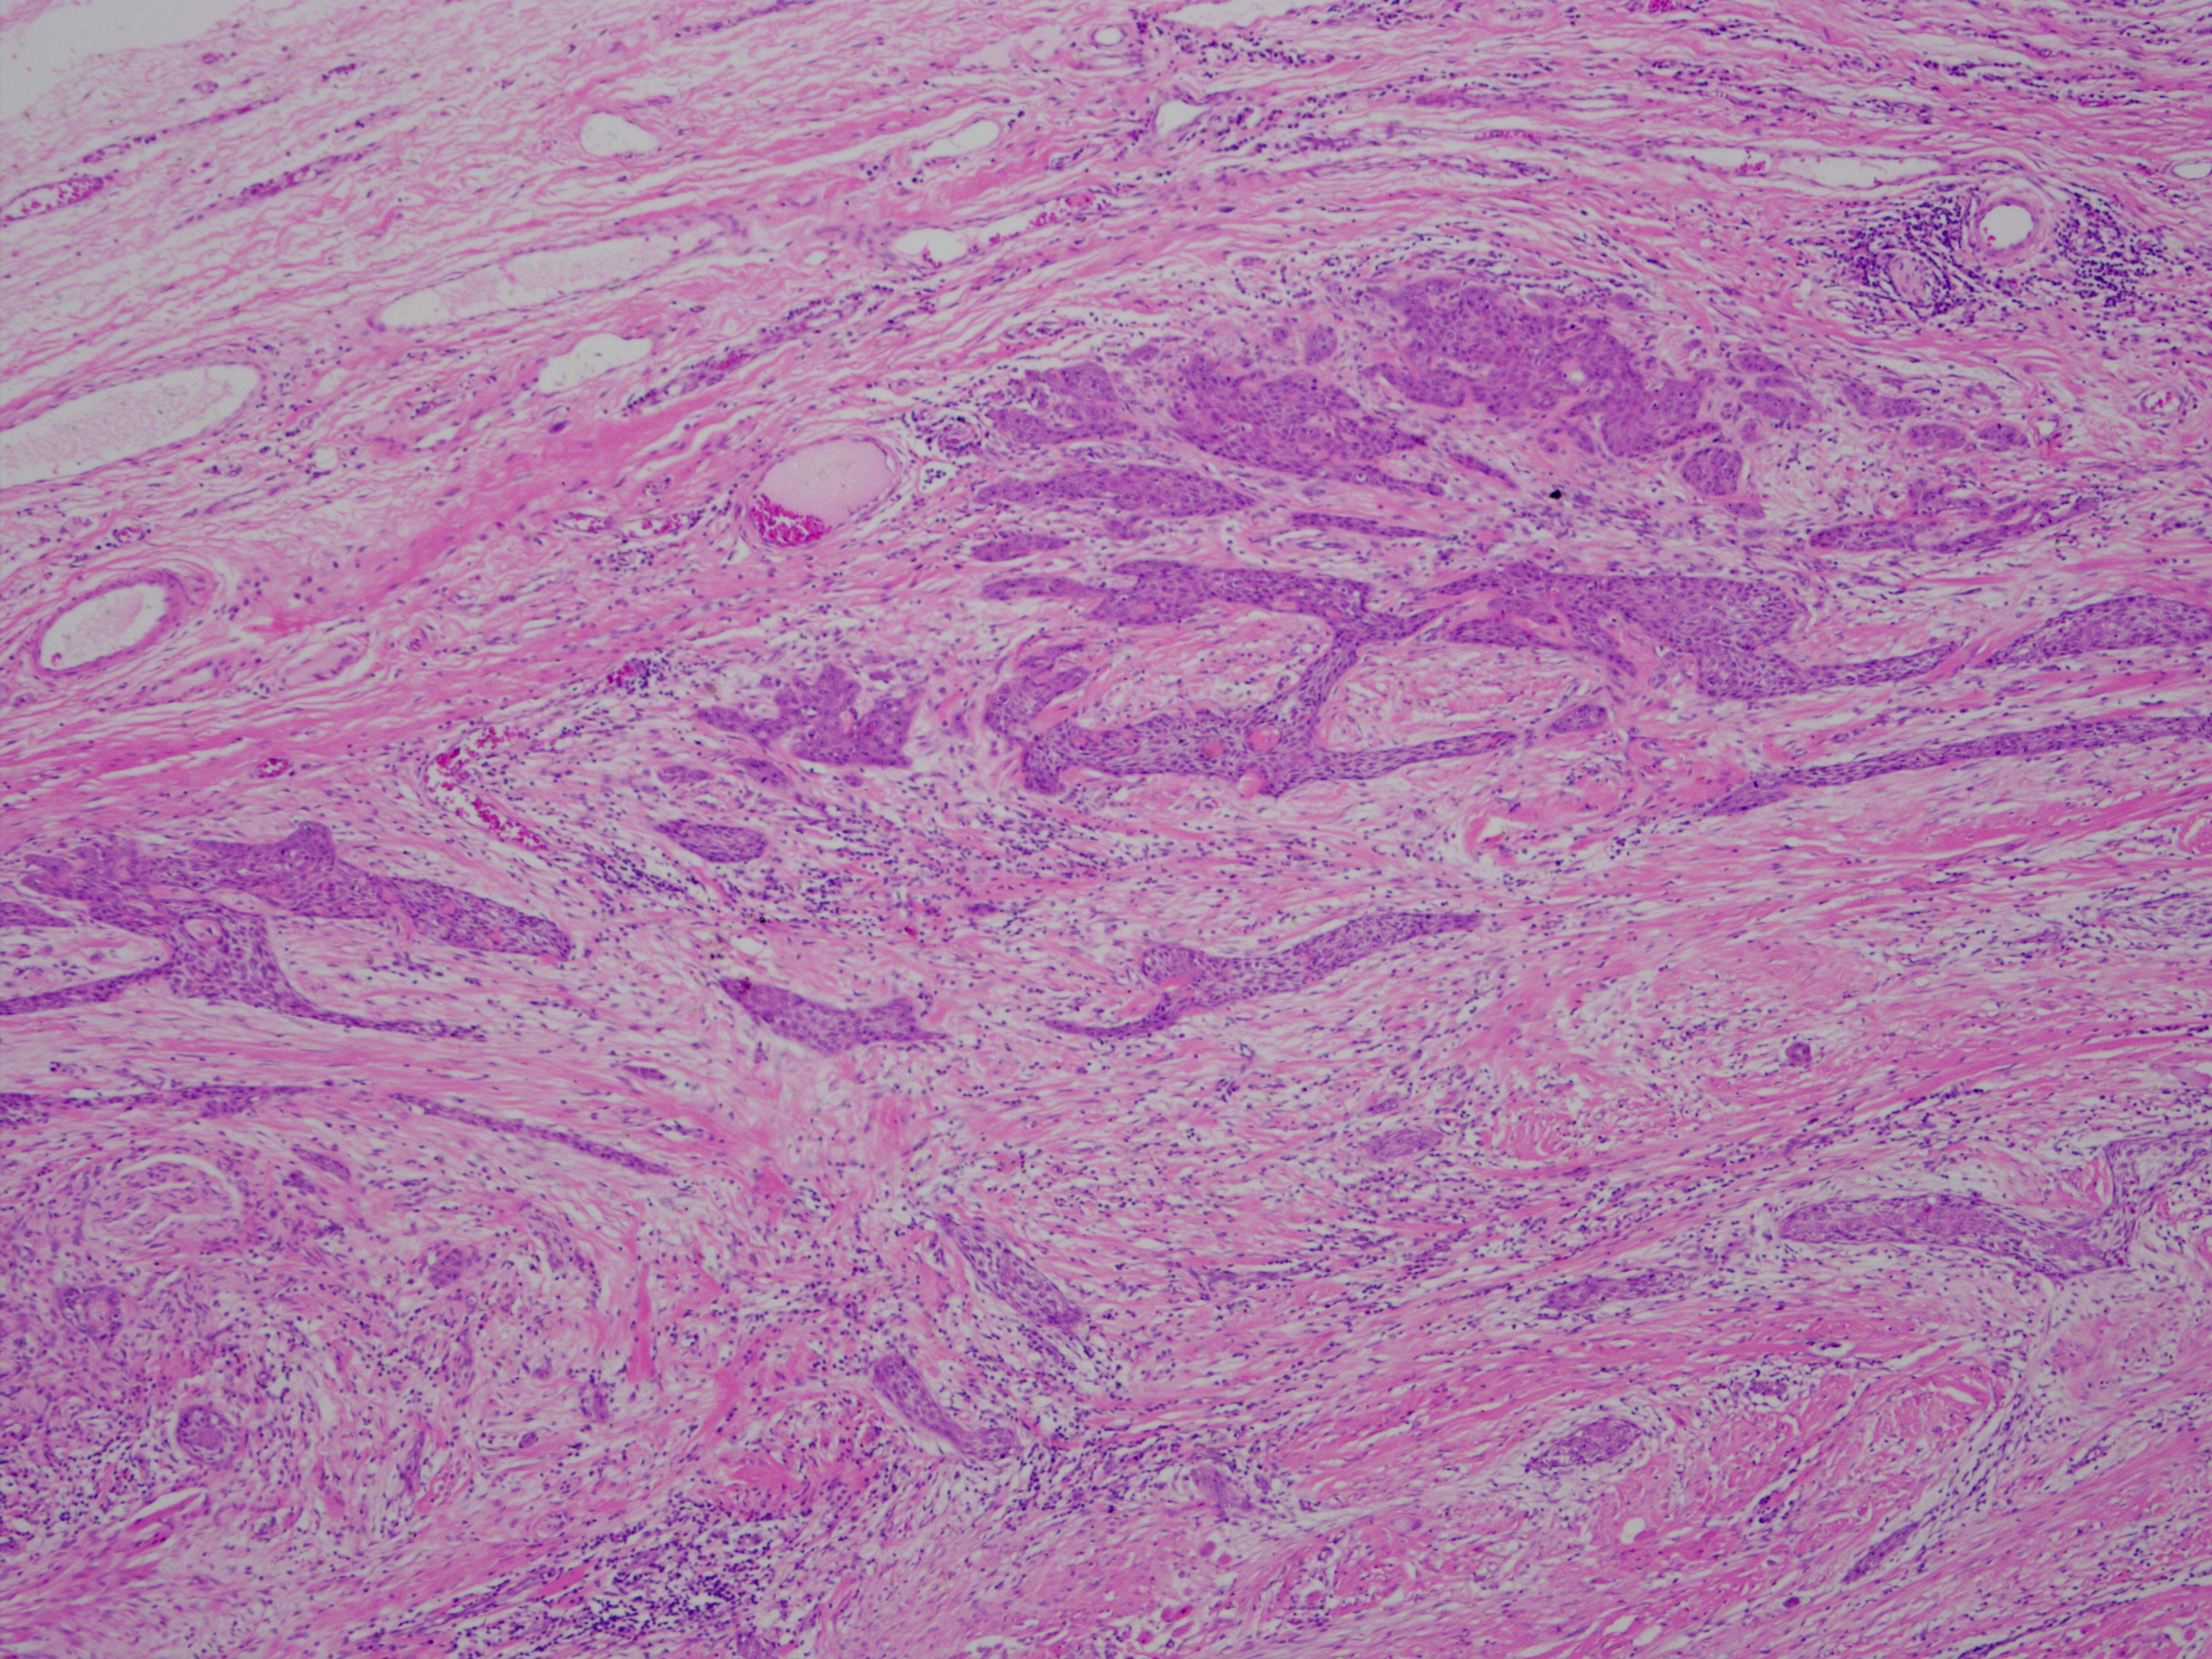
View 1: ×40.
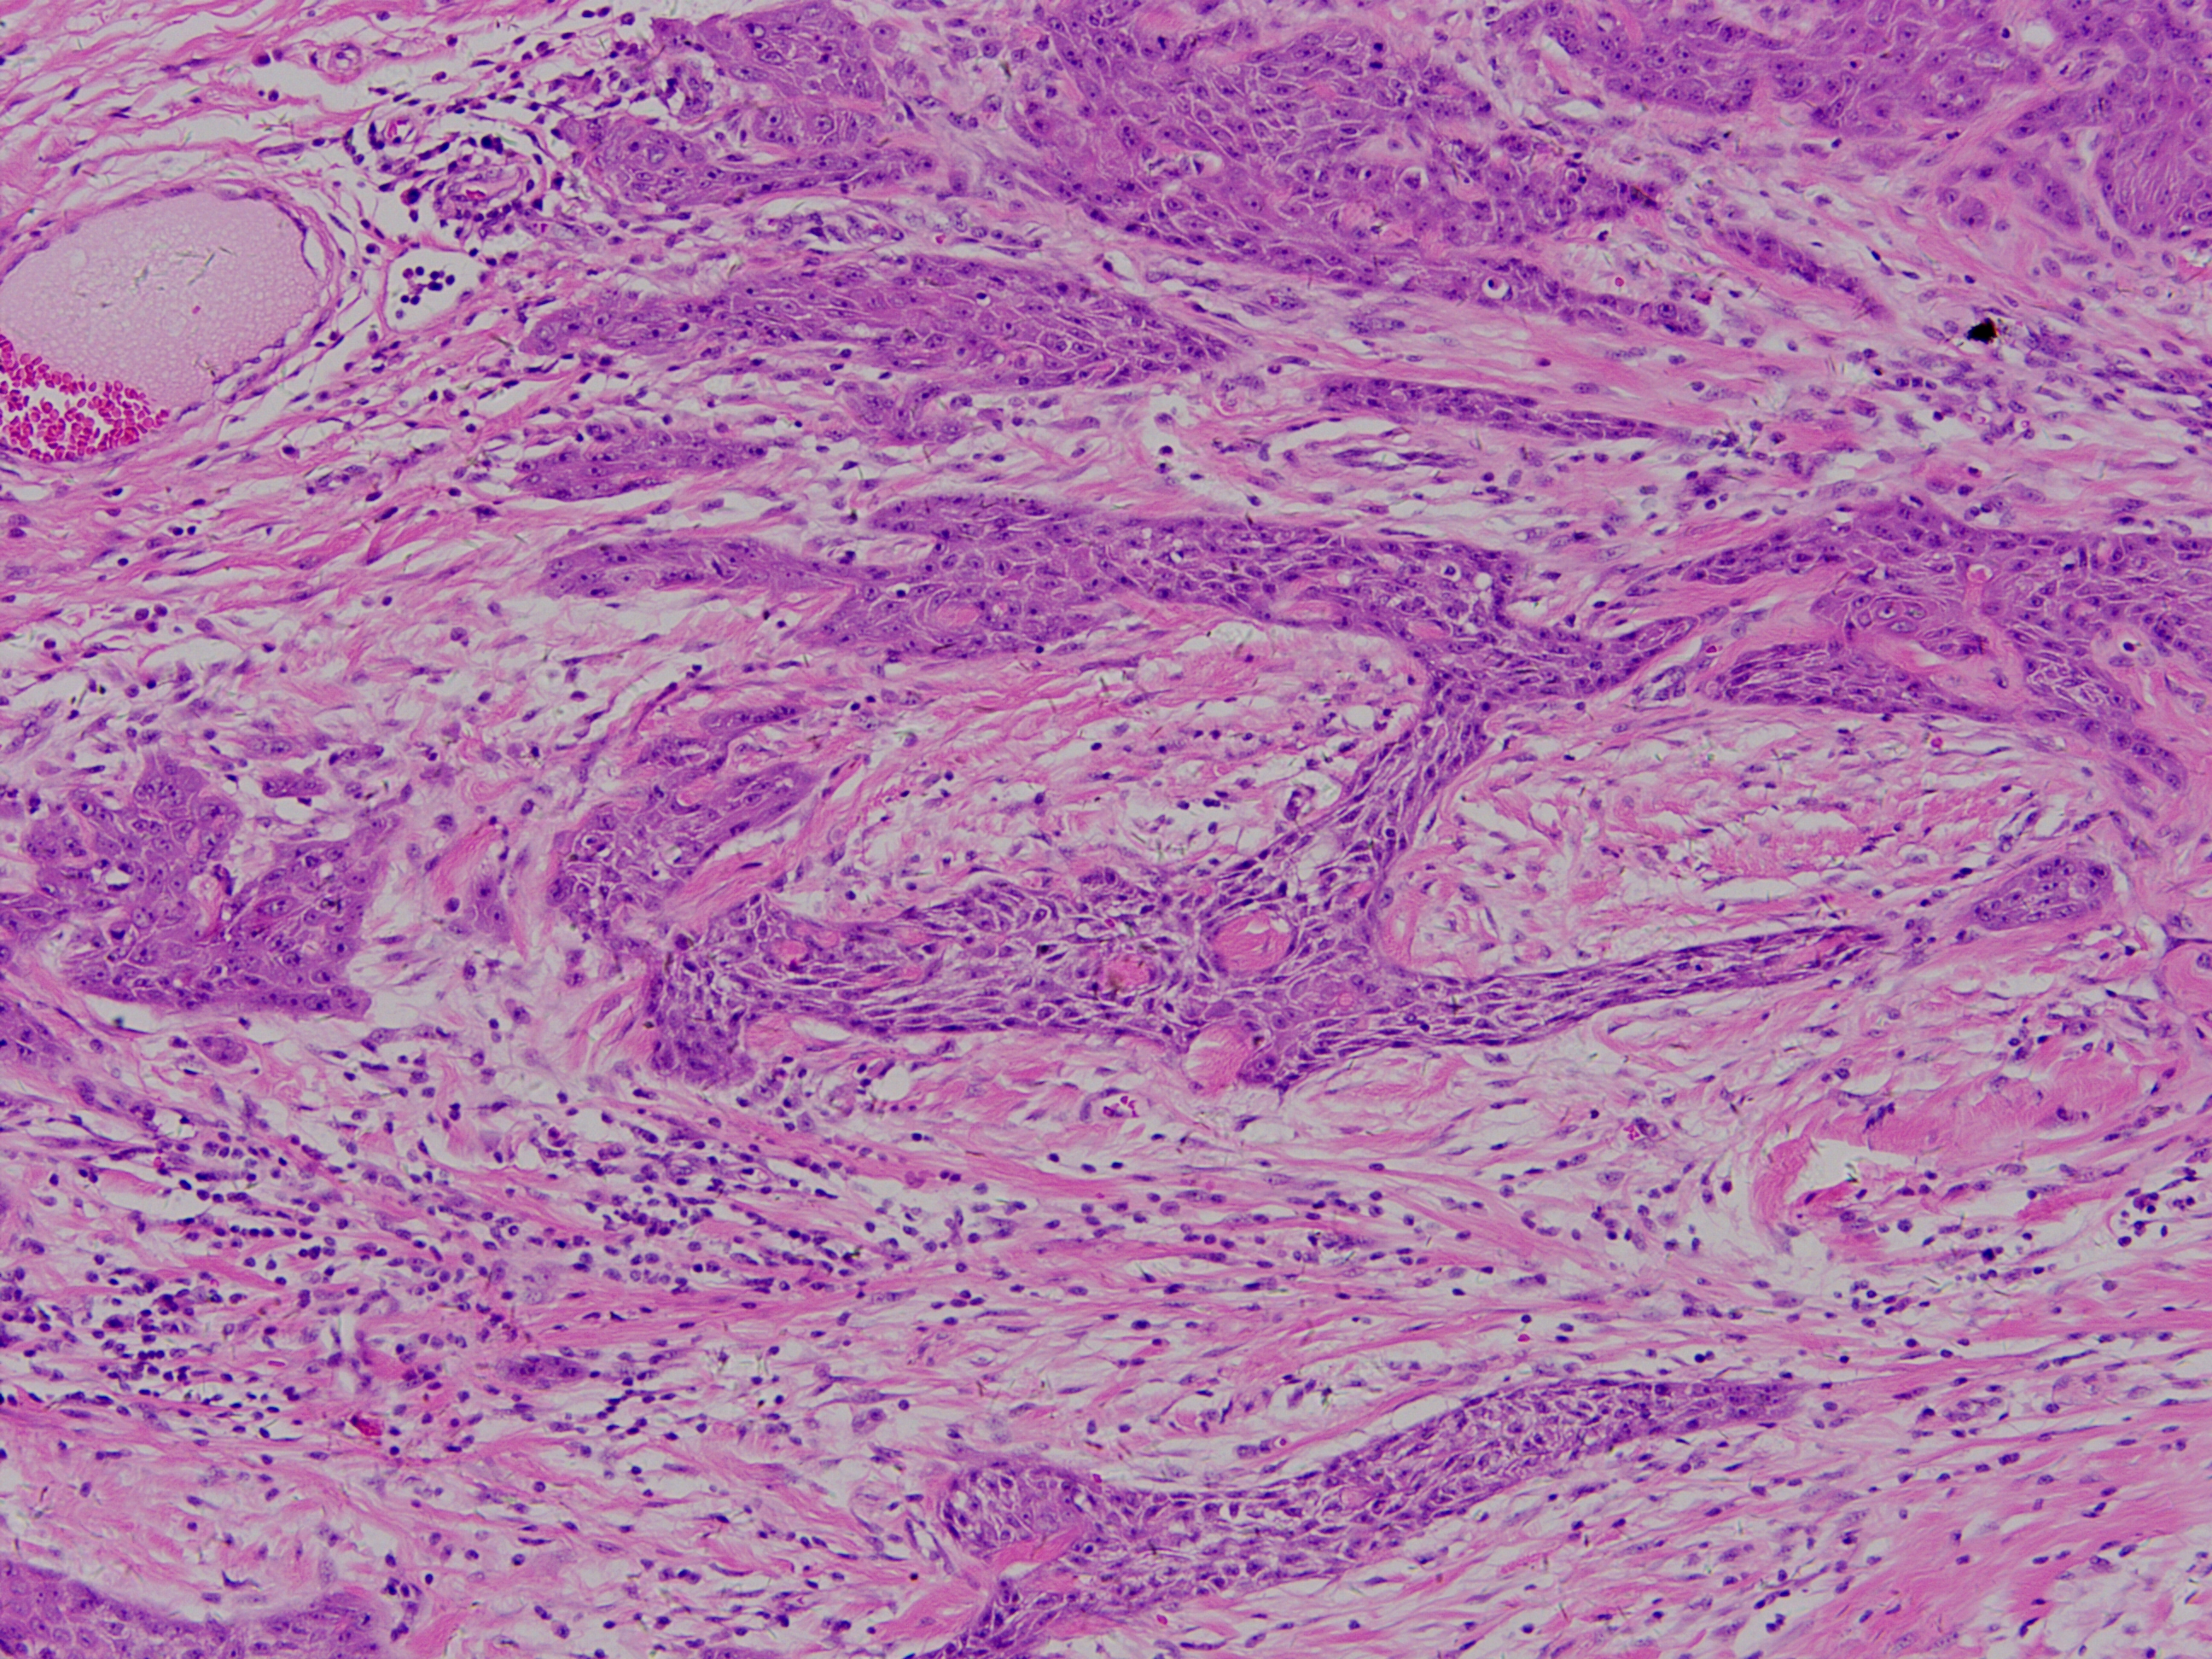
View 2: ×100.
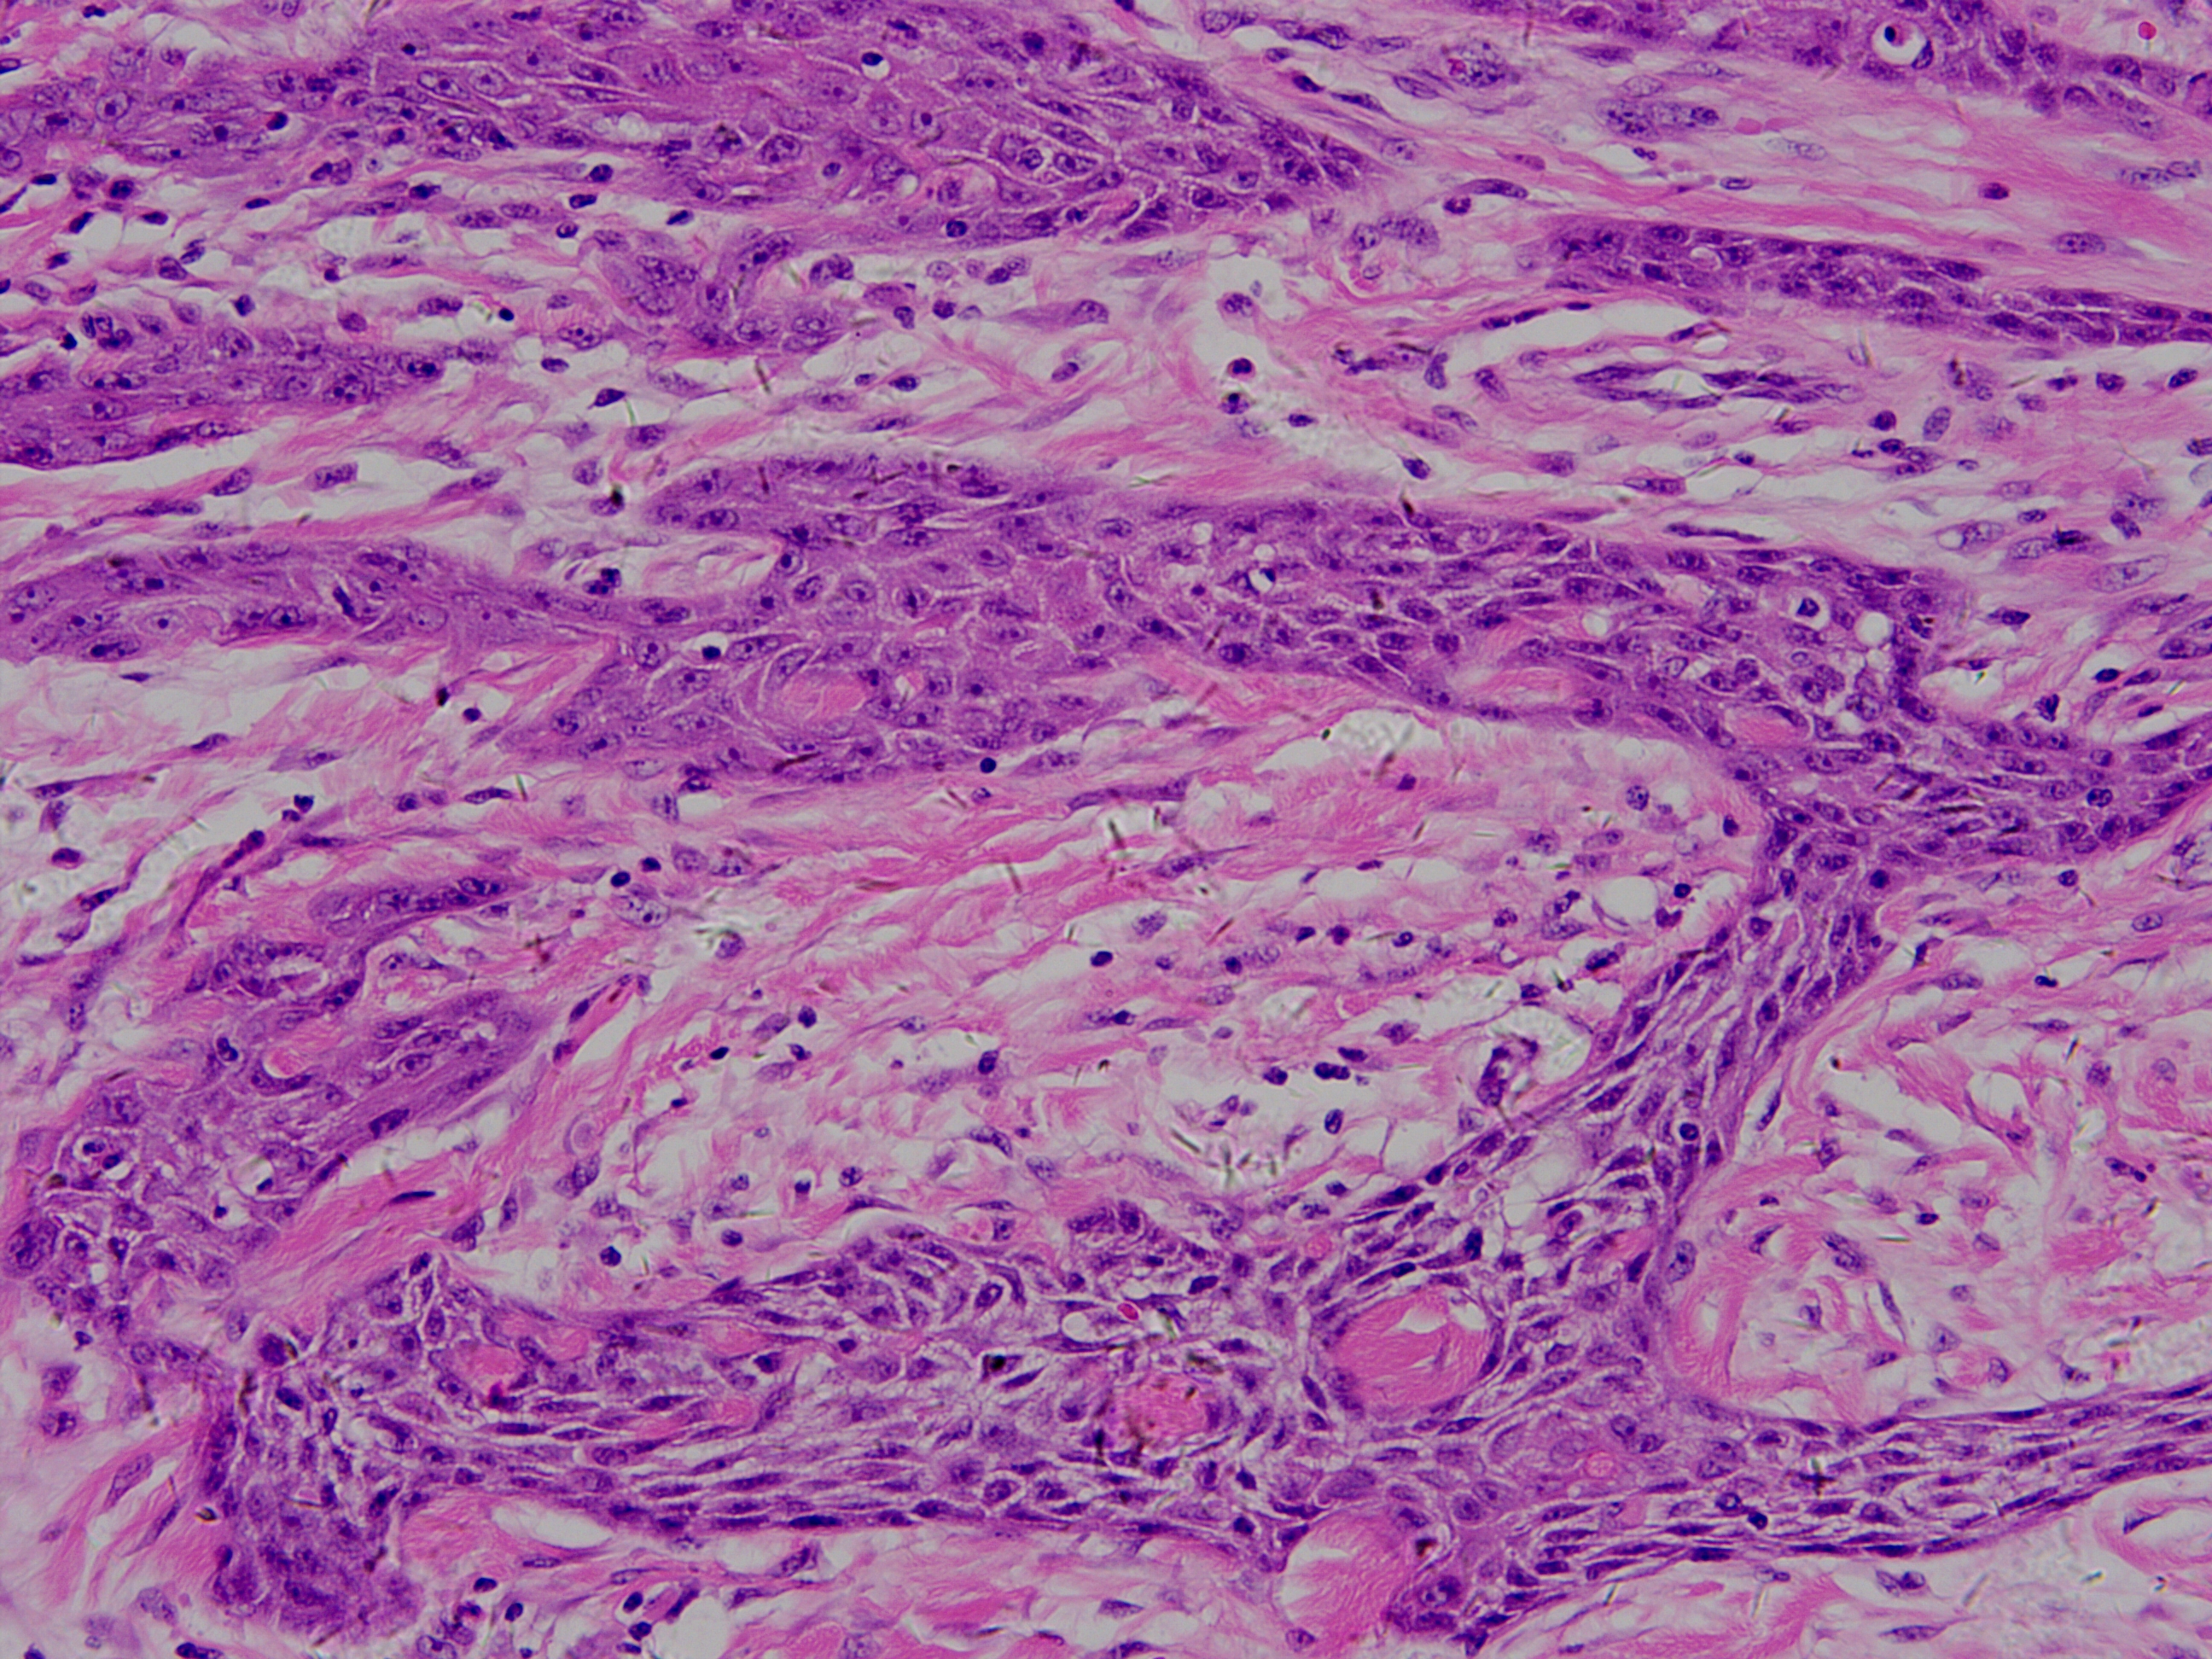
View 3: ×200.
Paraffin section from the tongue, H&E: three microscope photos from the core of the tumor.
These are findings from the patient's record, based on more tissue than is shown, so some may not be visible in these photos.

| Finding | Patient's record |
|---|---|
| Diagnosis | squamous cell carcinoma |
| Histologic grade | moderately differentiated |
| Perineural invasion | none recorded |
| Vascular invasion | none recorded |
| Regional lymph node metastasis | none recorded |
| Resection margin | negative |